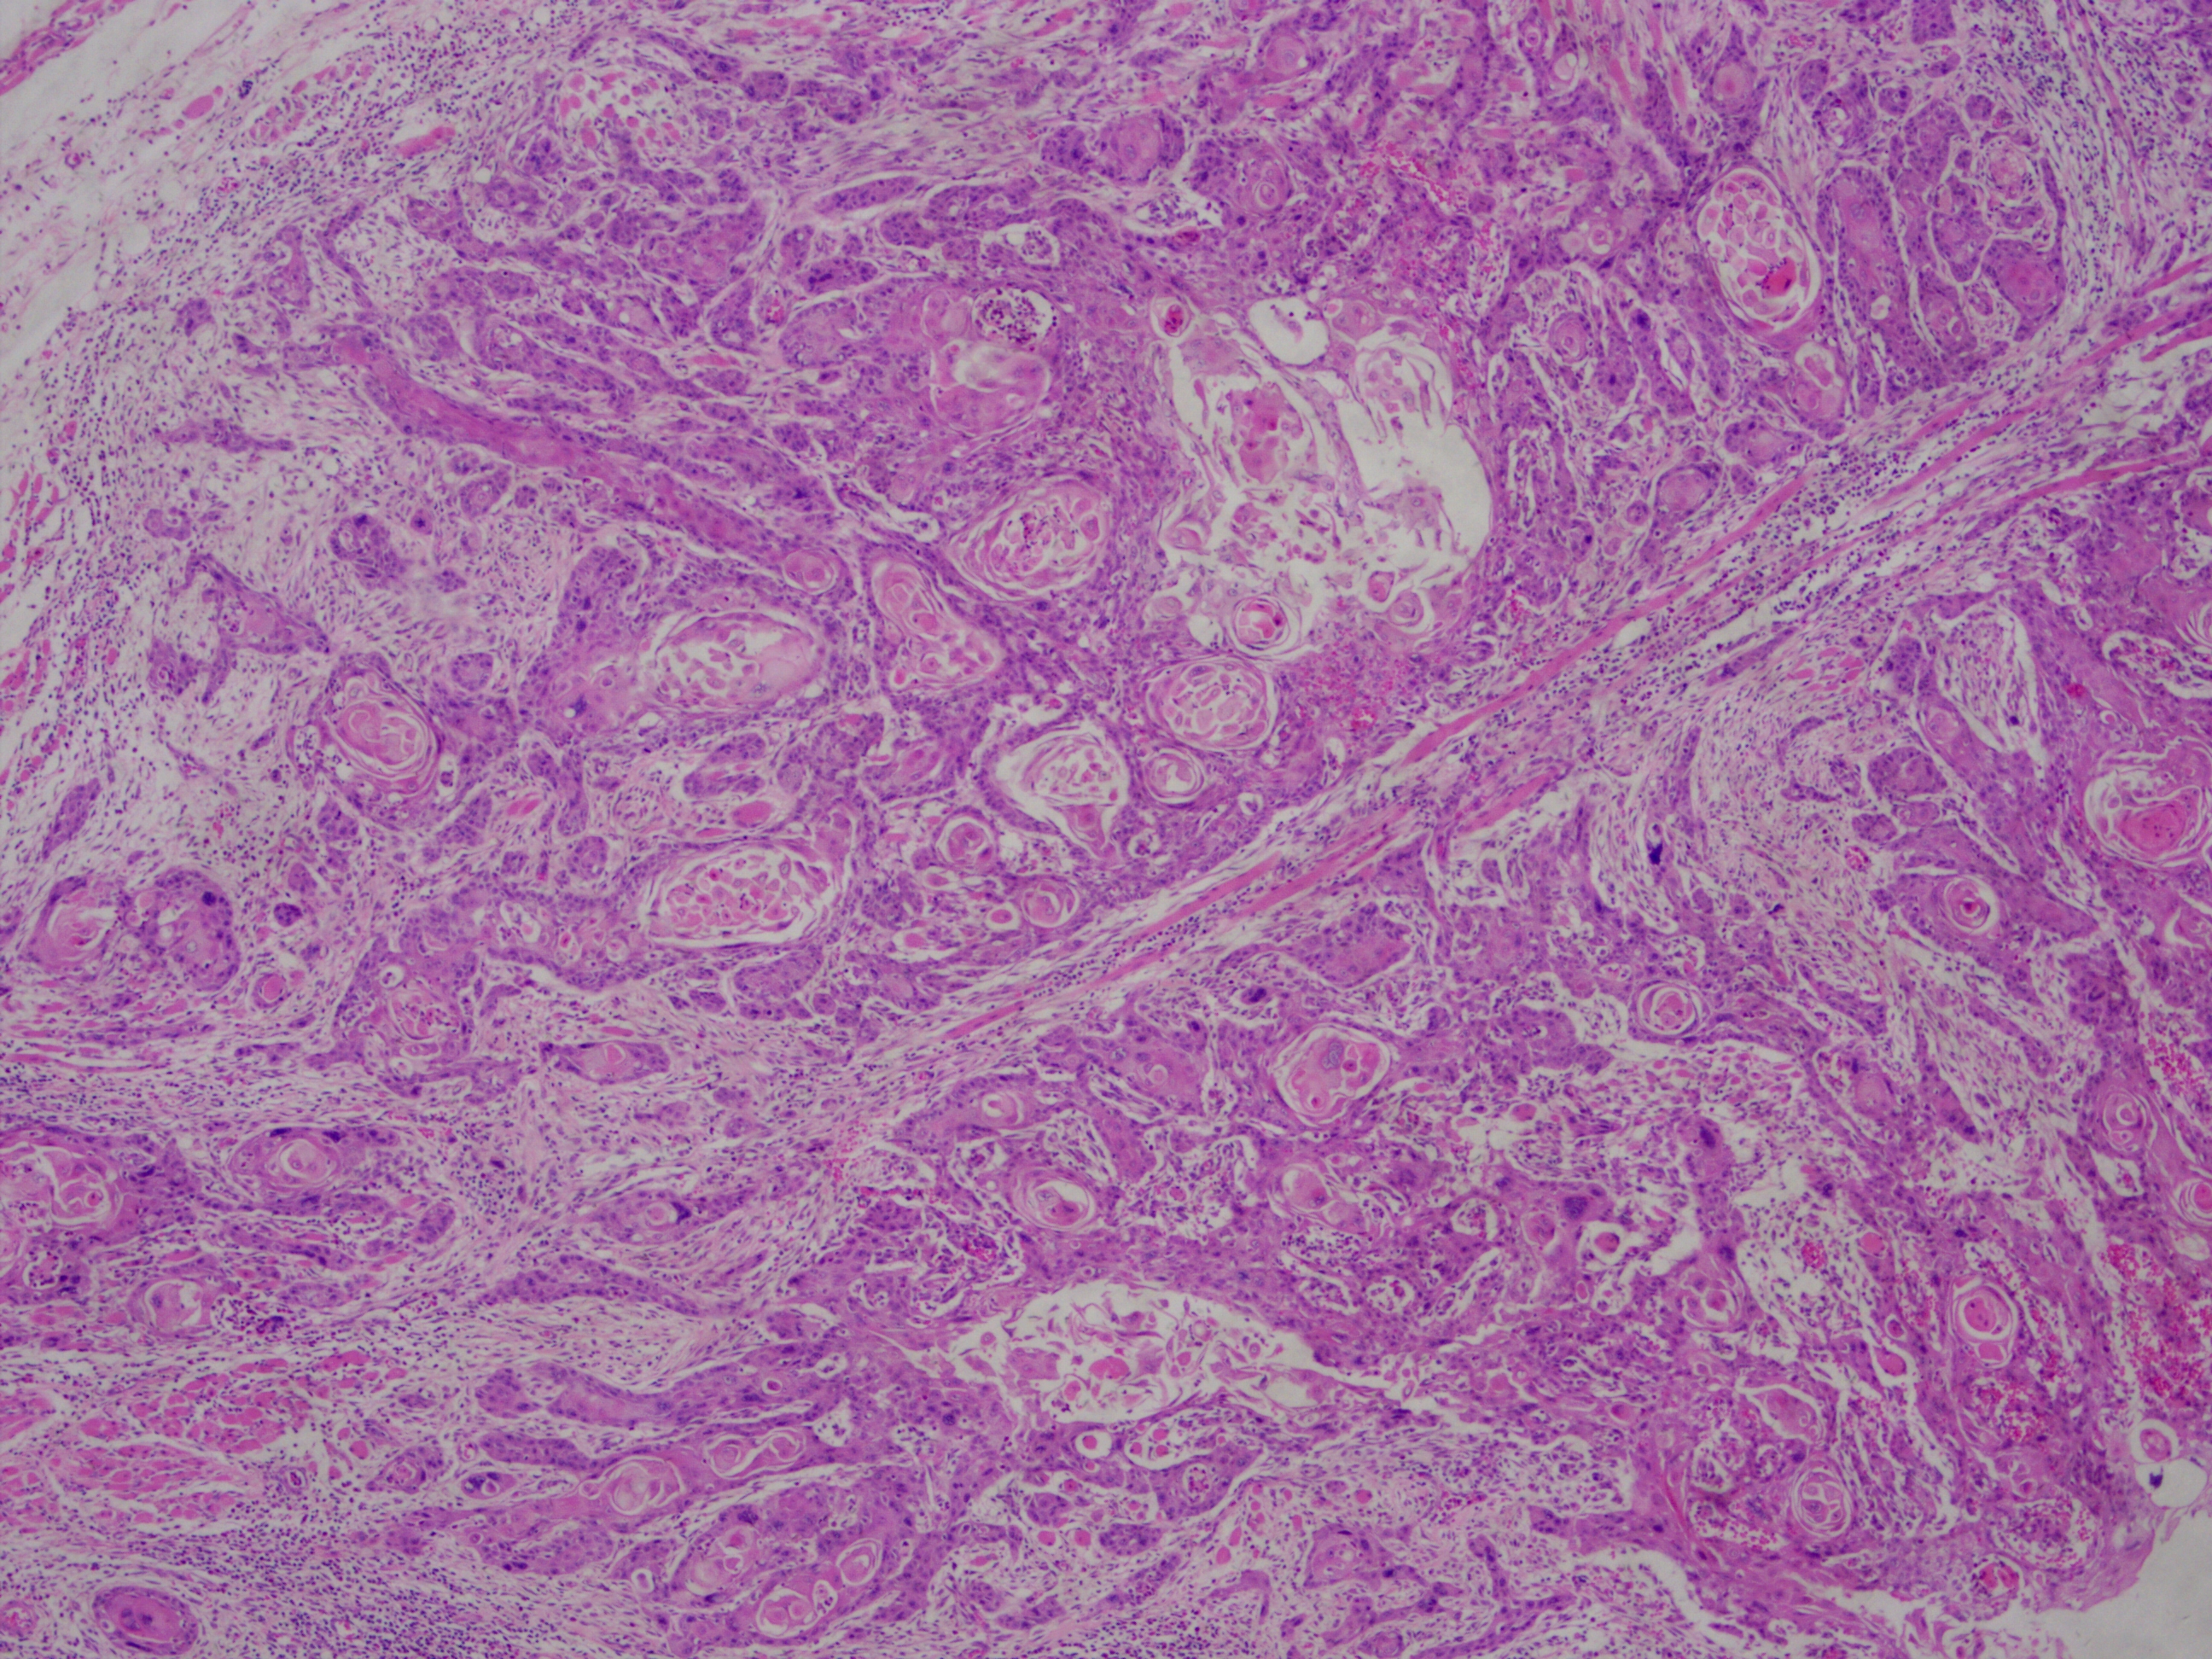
Image 1: H&E stain, original magnification ×40.
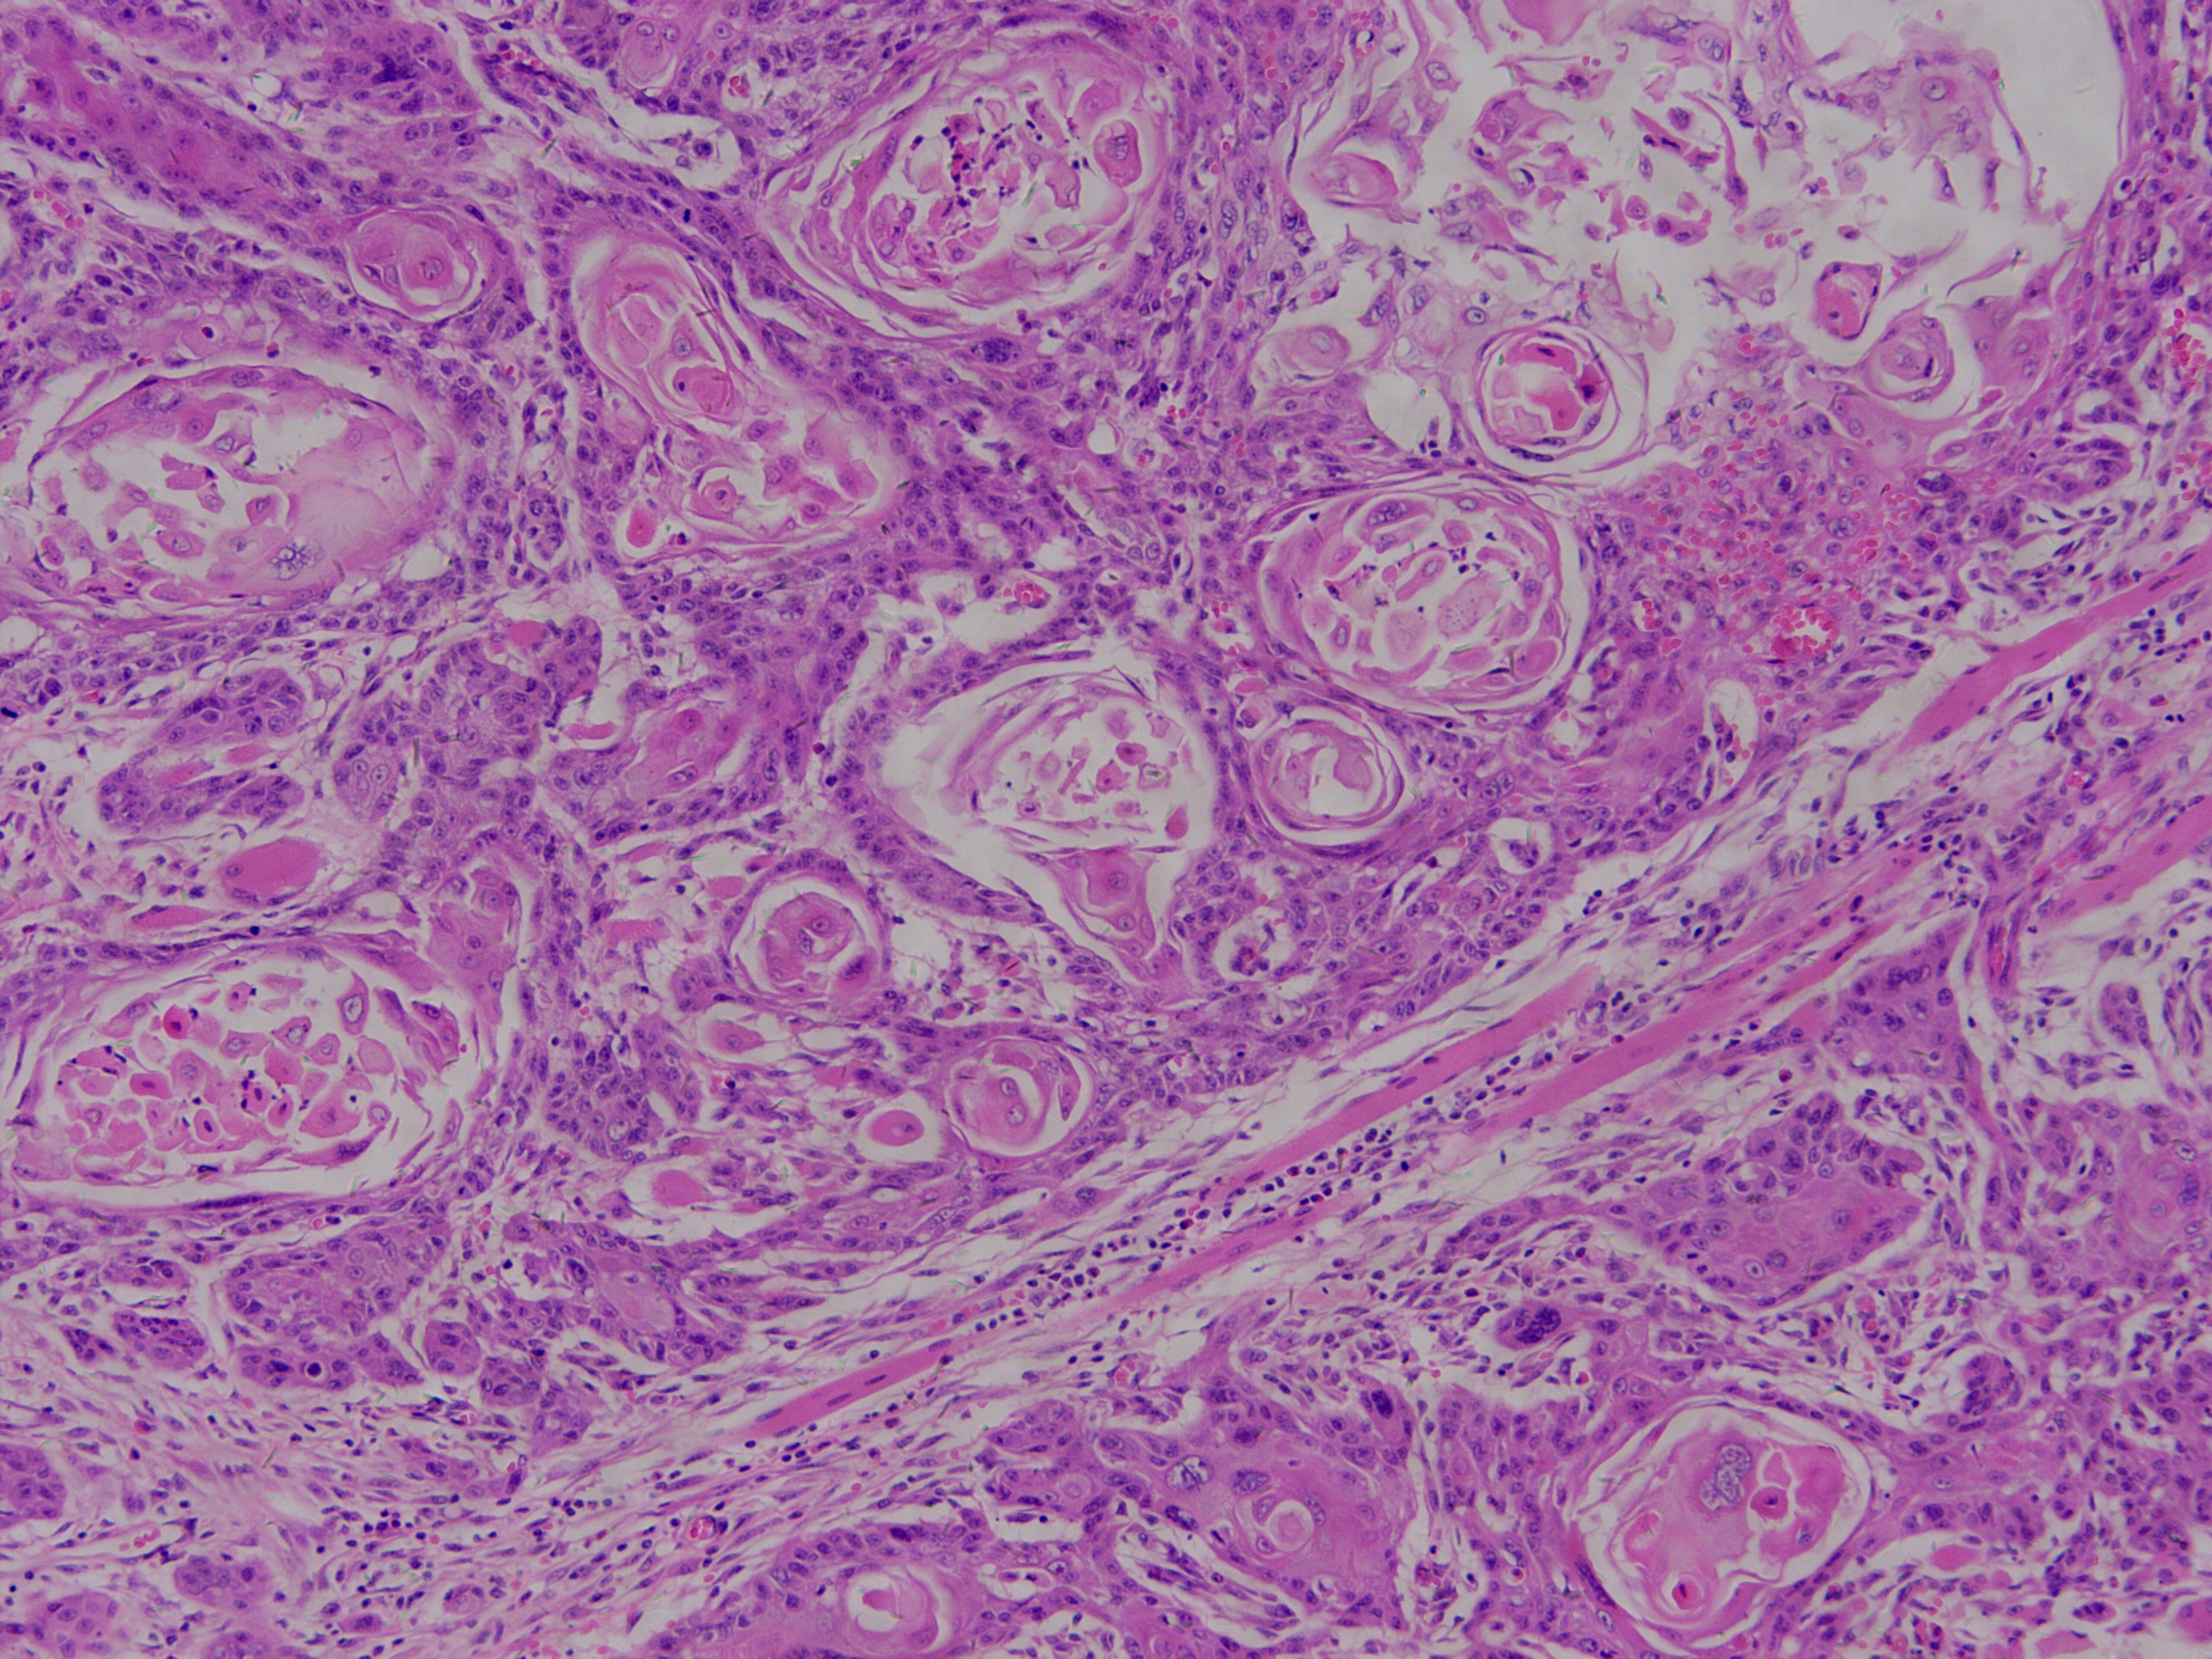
Image 2: H&E stain, original magnification ×100.
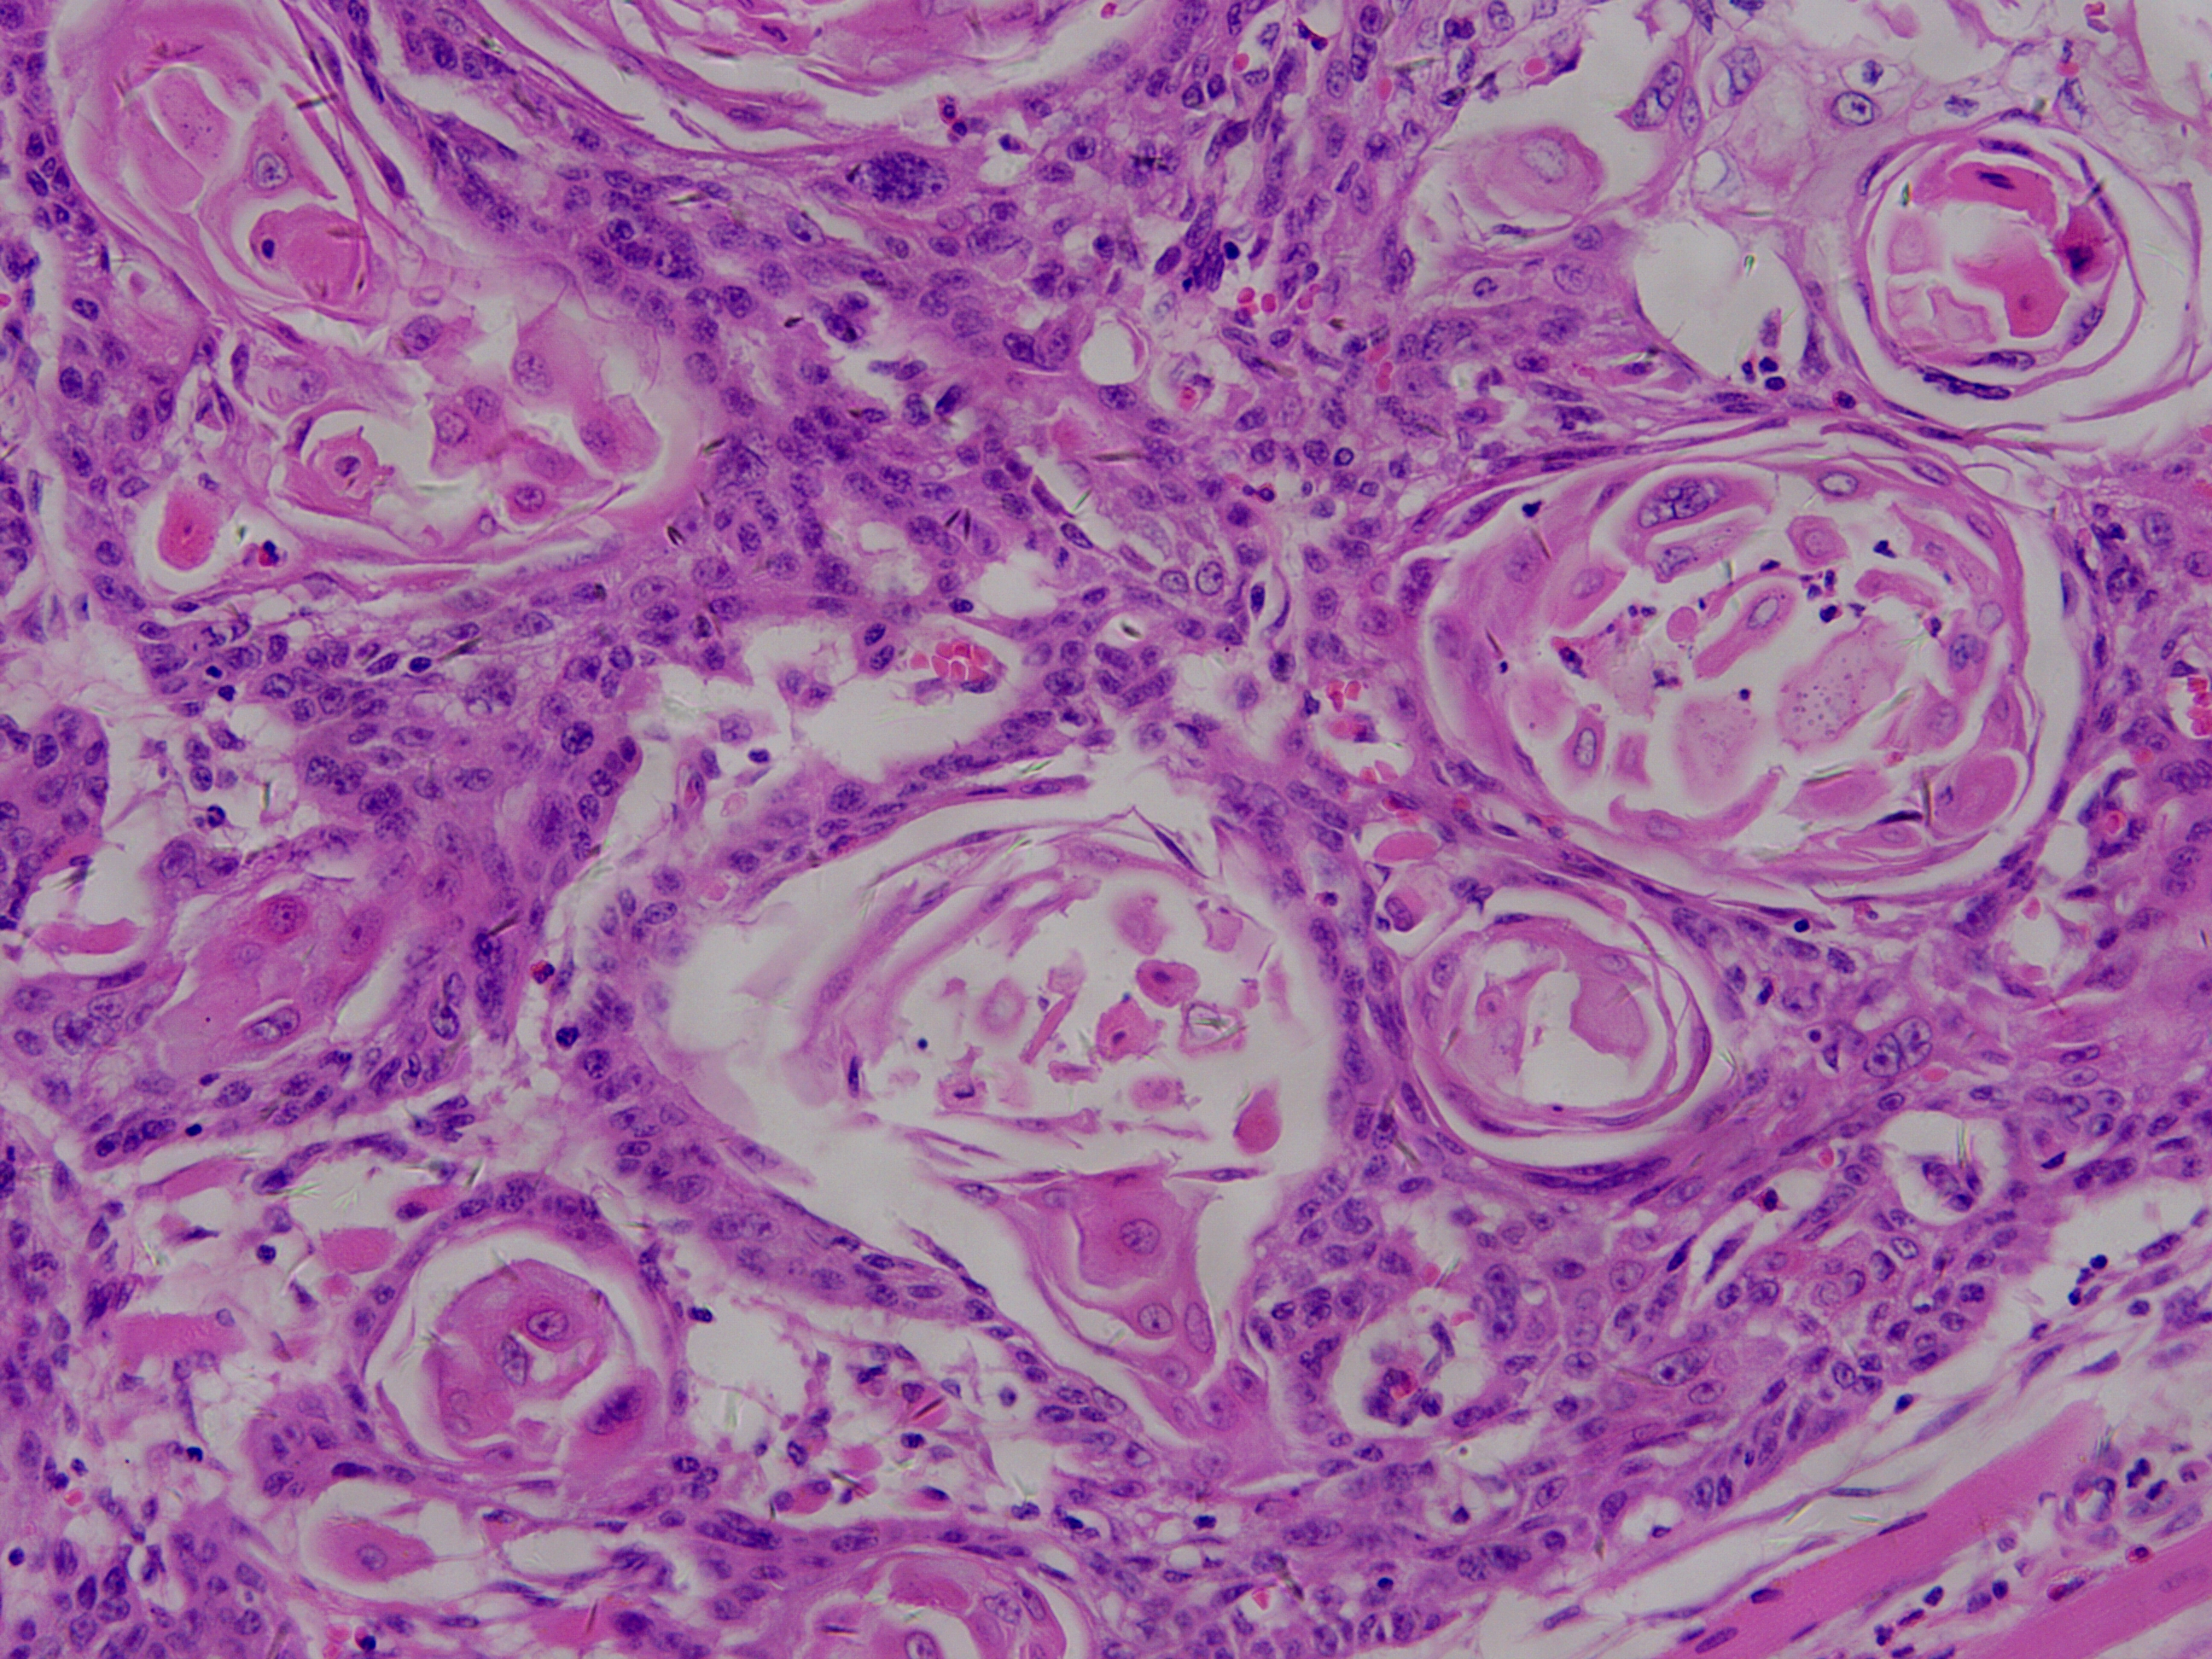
Image 3: H&E stain, original magnification ×200.
H&E-stained tissue from a patient who had surgery for a lesion of the tongue. The photos show the central part of the tumor.
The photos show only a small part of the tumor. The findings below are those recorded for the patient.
The diagnosis is well differentiated squamous cell carcinoma (G1). Recorded findings include metastasis to head and neck lymph nodes. There is no record of vascular invasion or perineural invasion (PNI). The resection margin was clear of tumor.